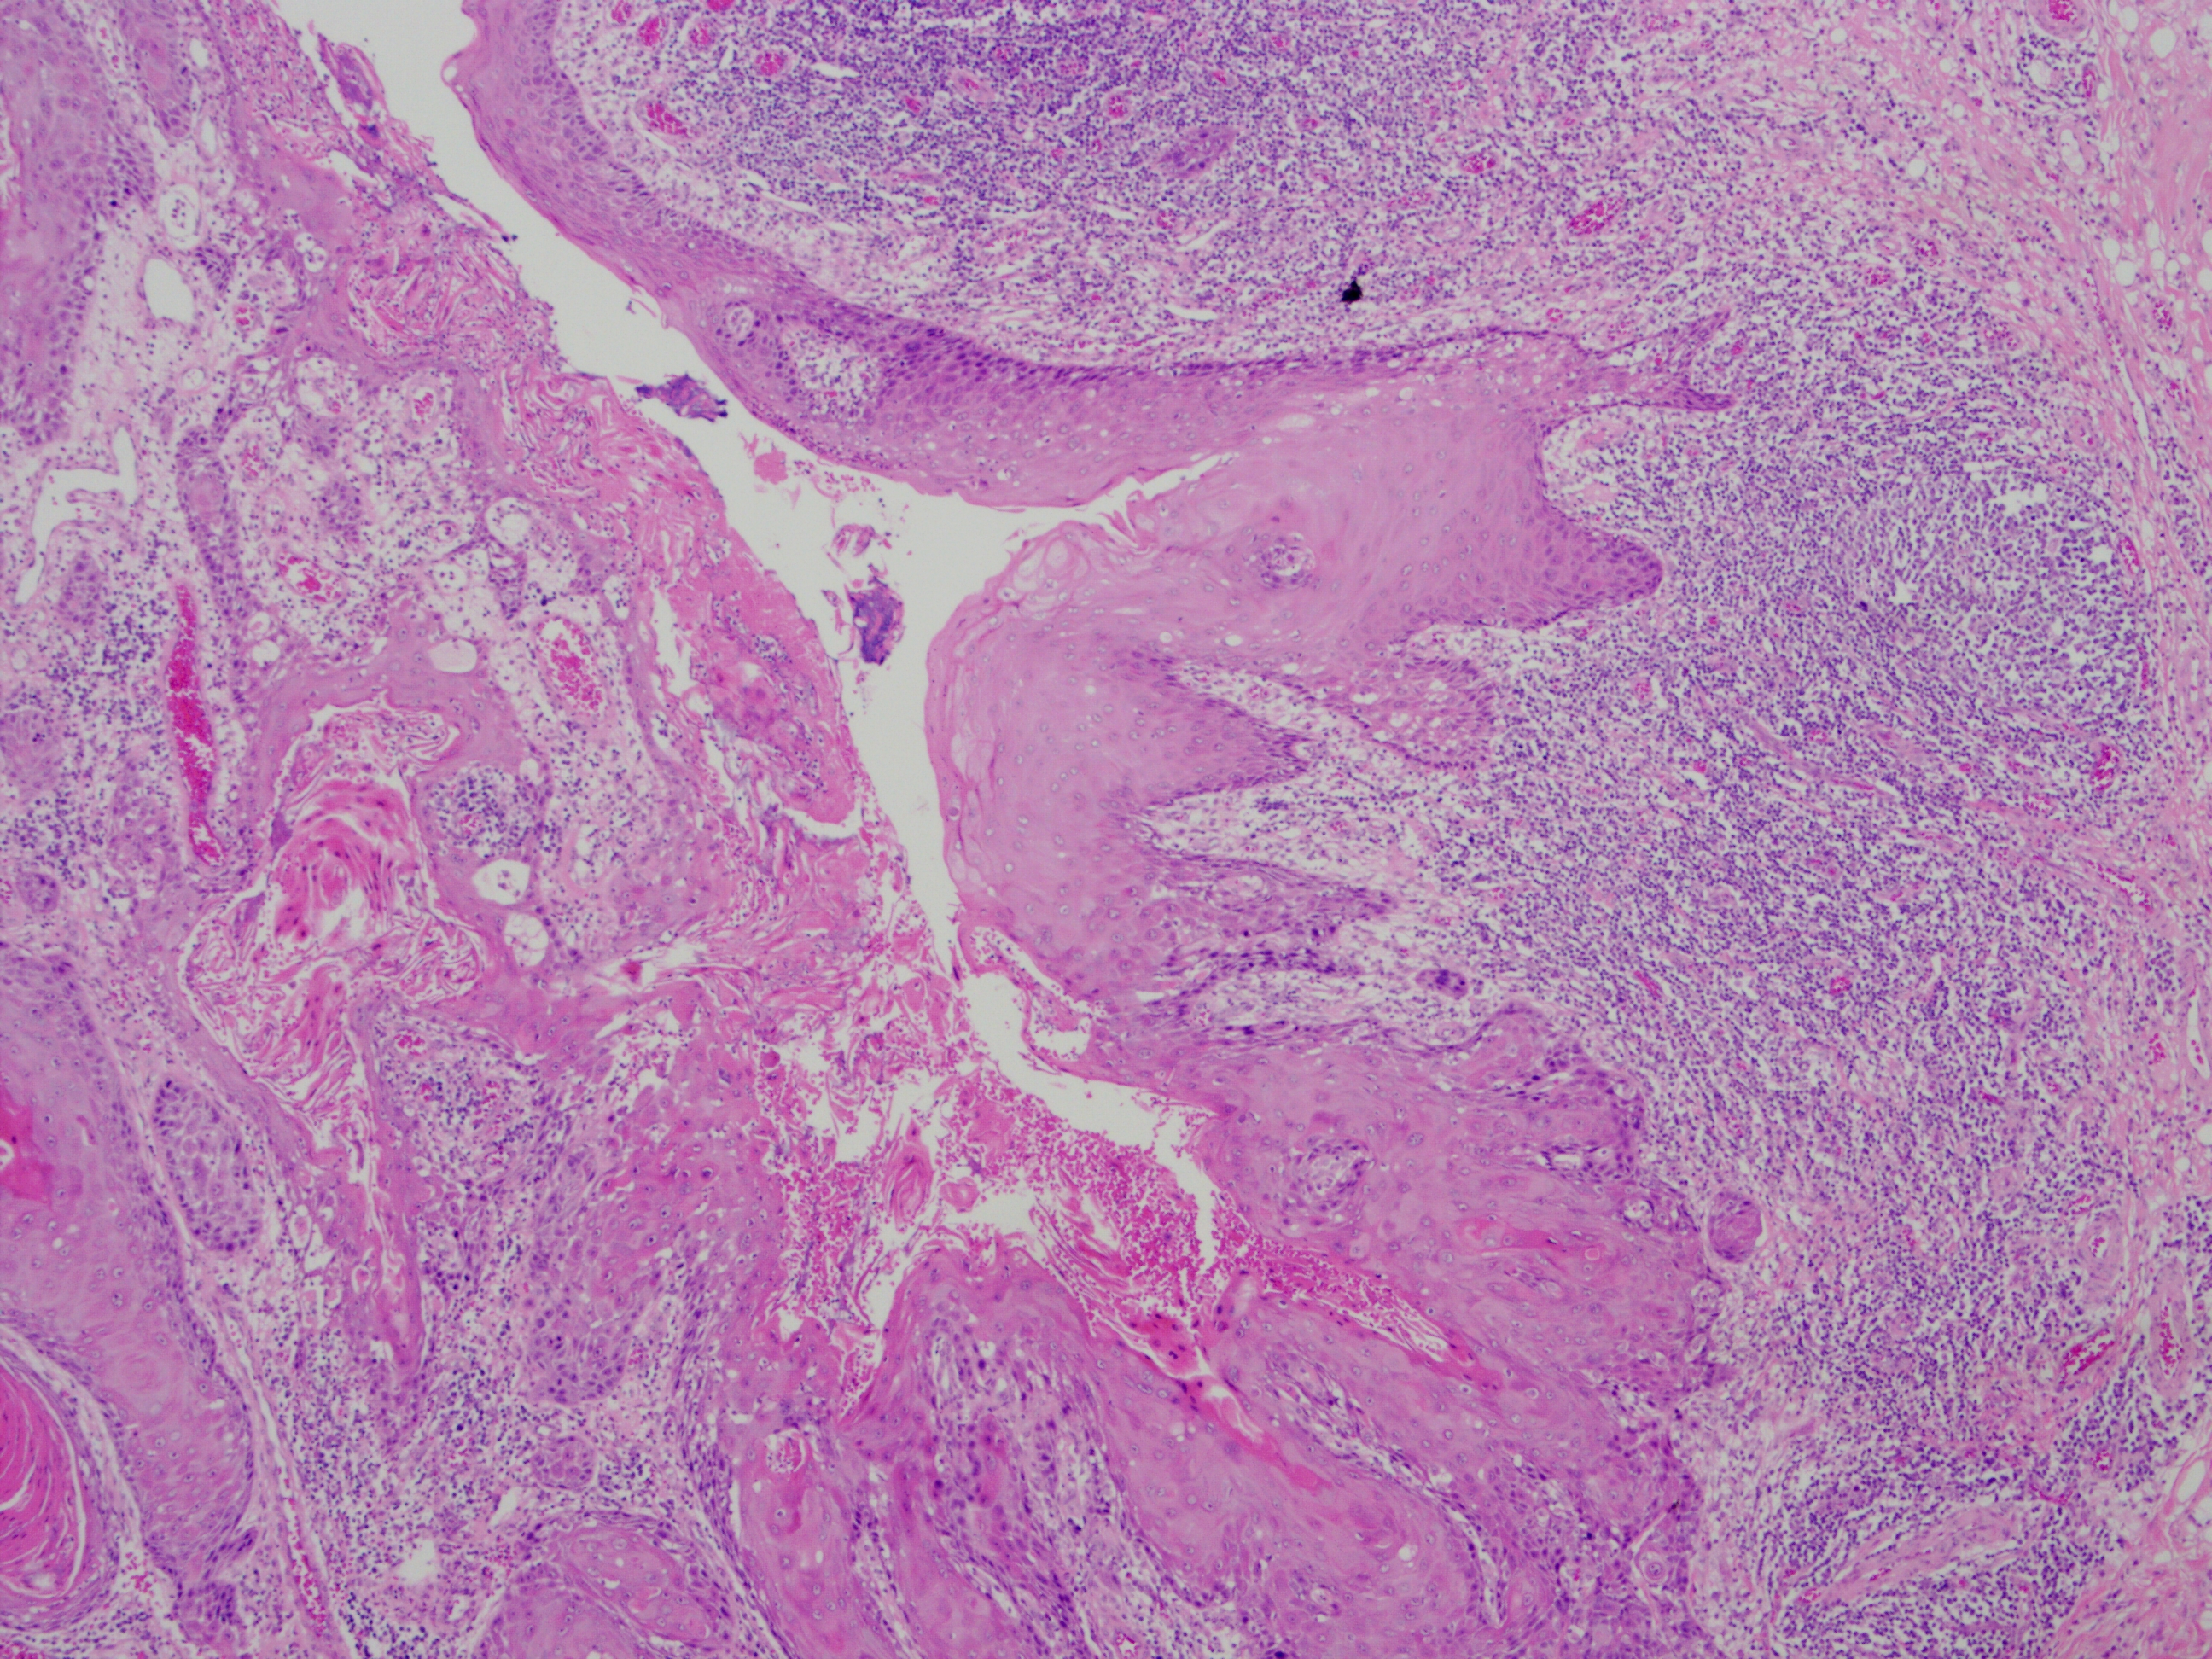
(H&E, original magnification ×40)
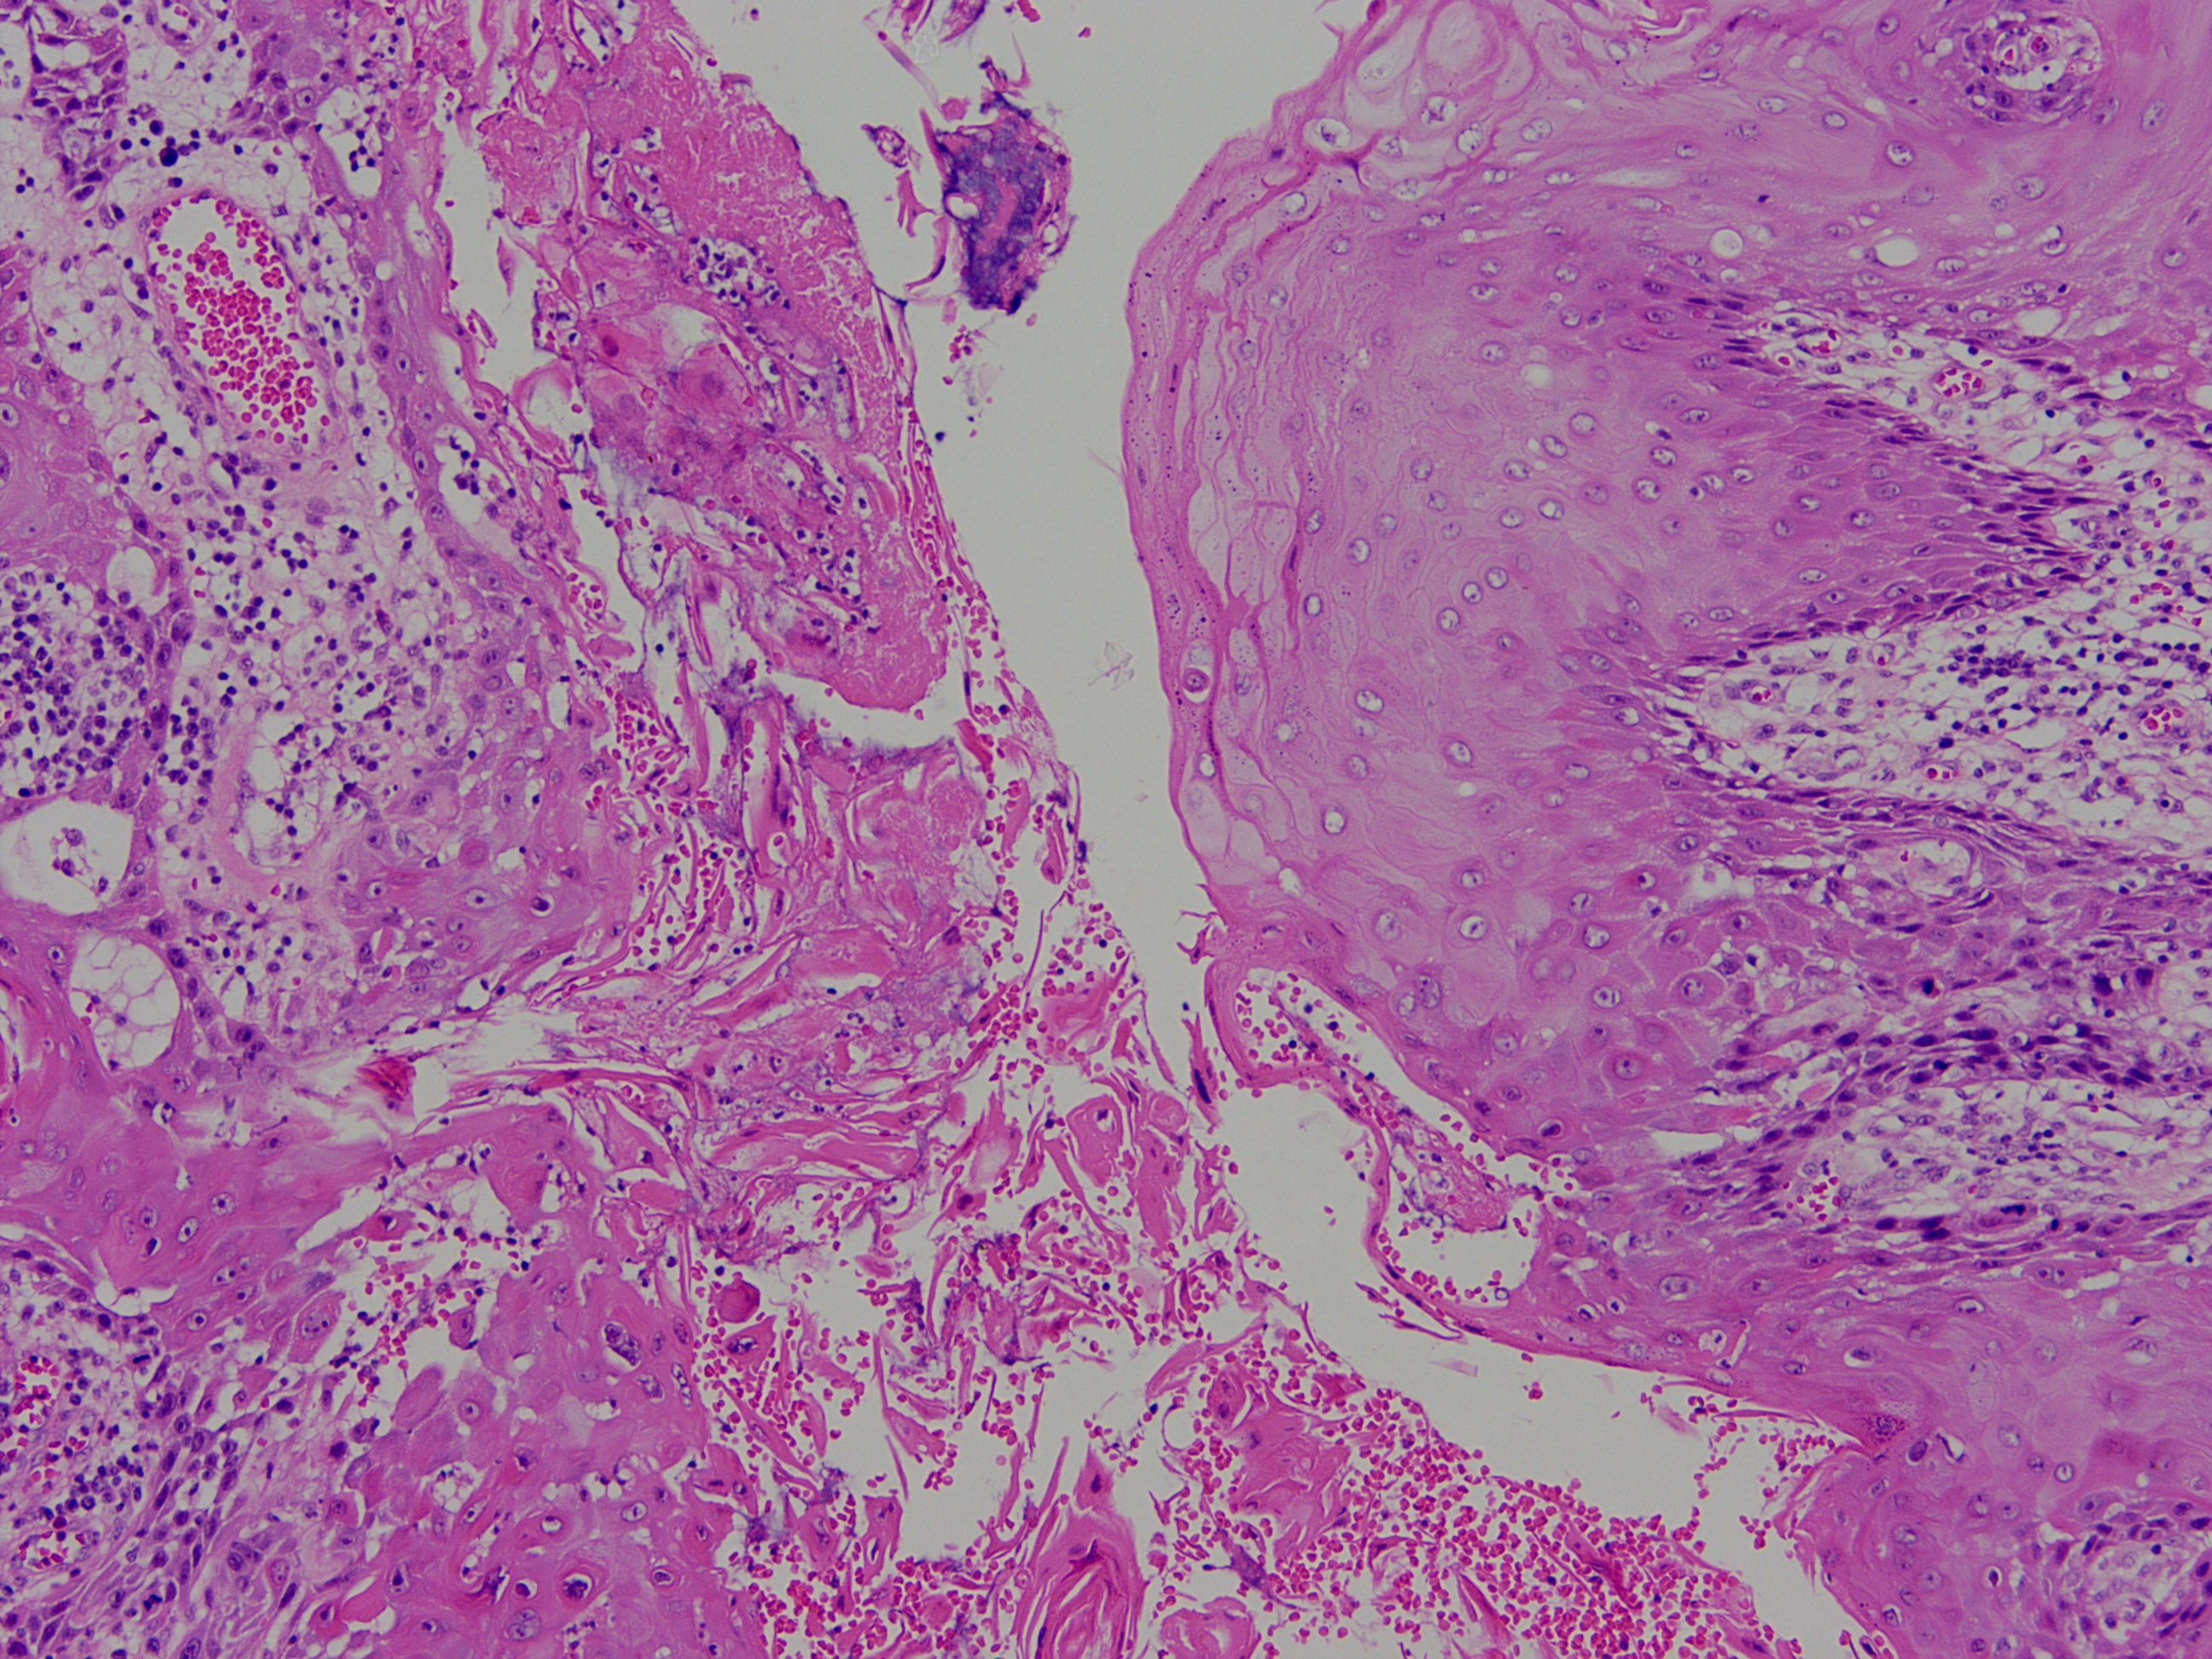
(H&E, original magnification ×100)
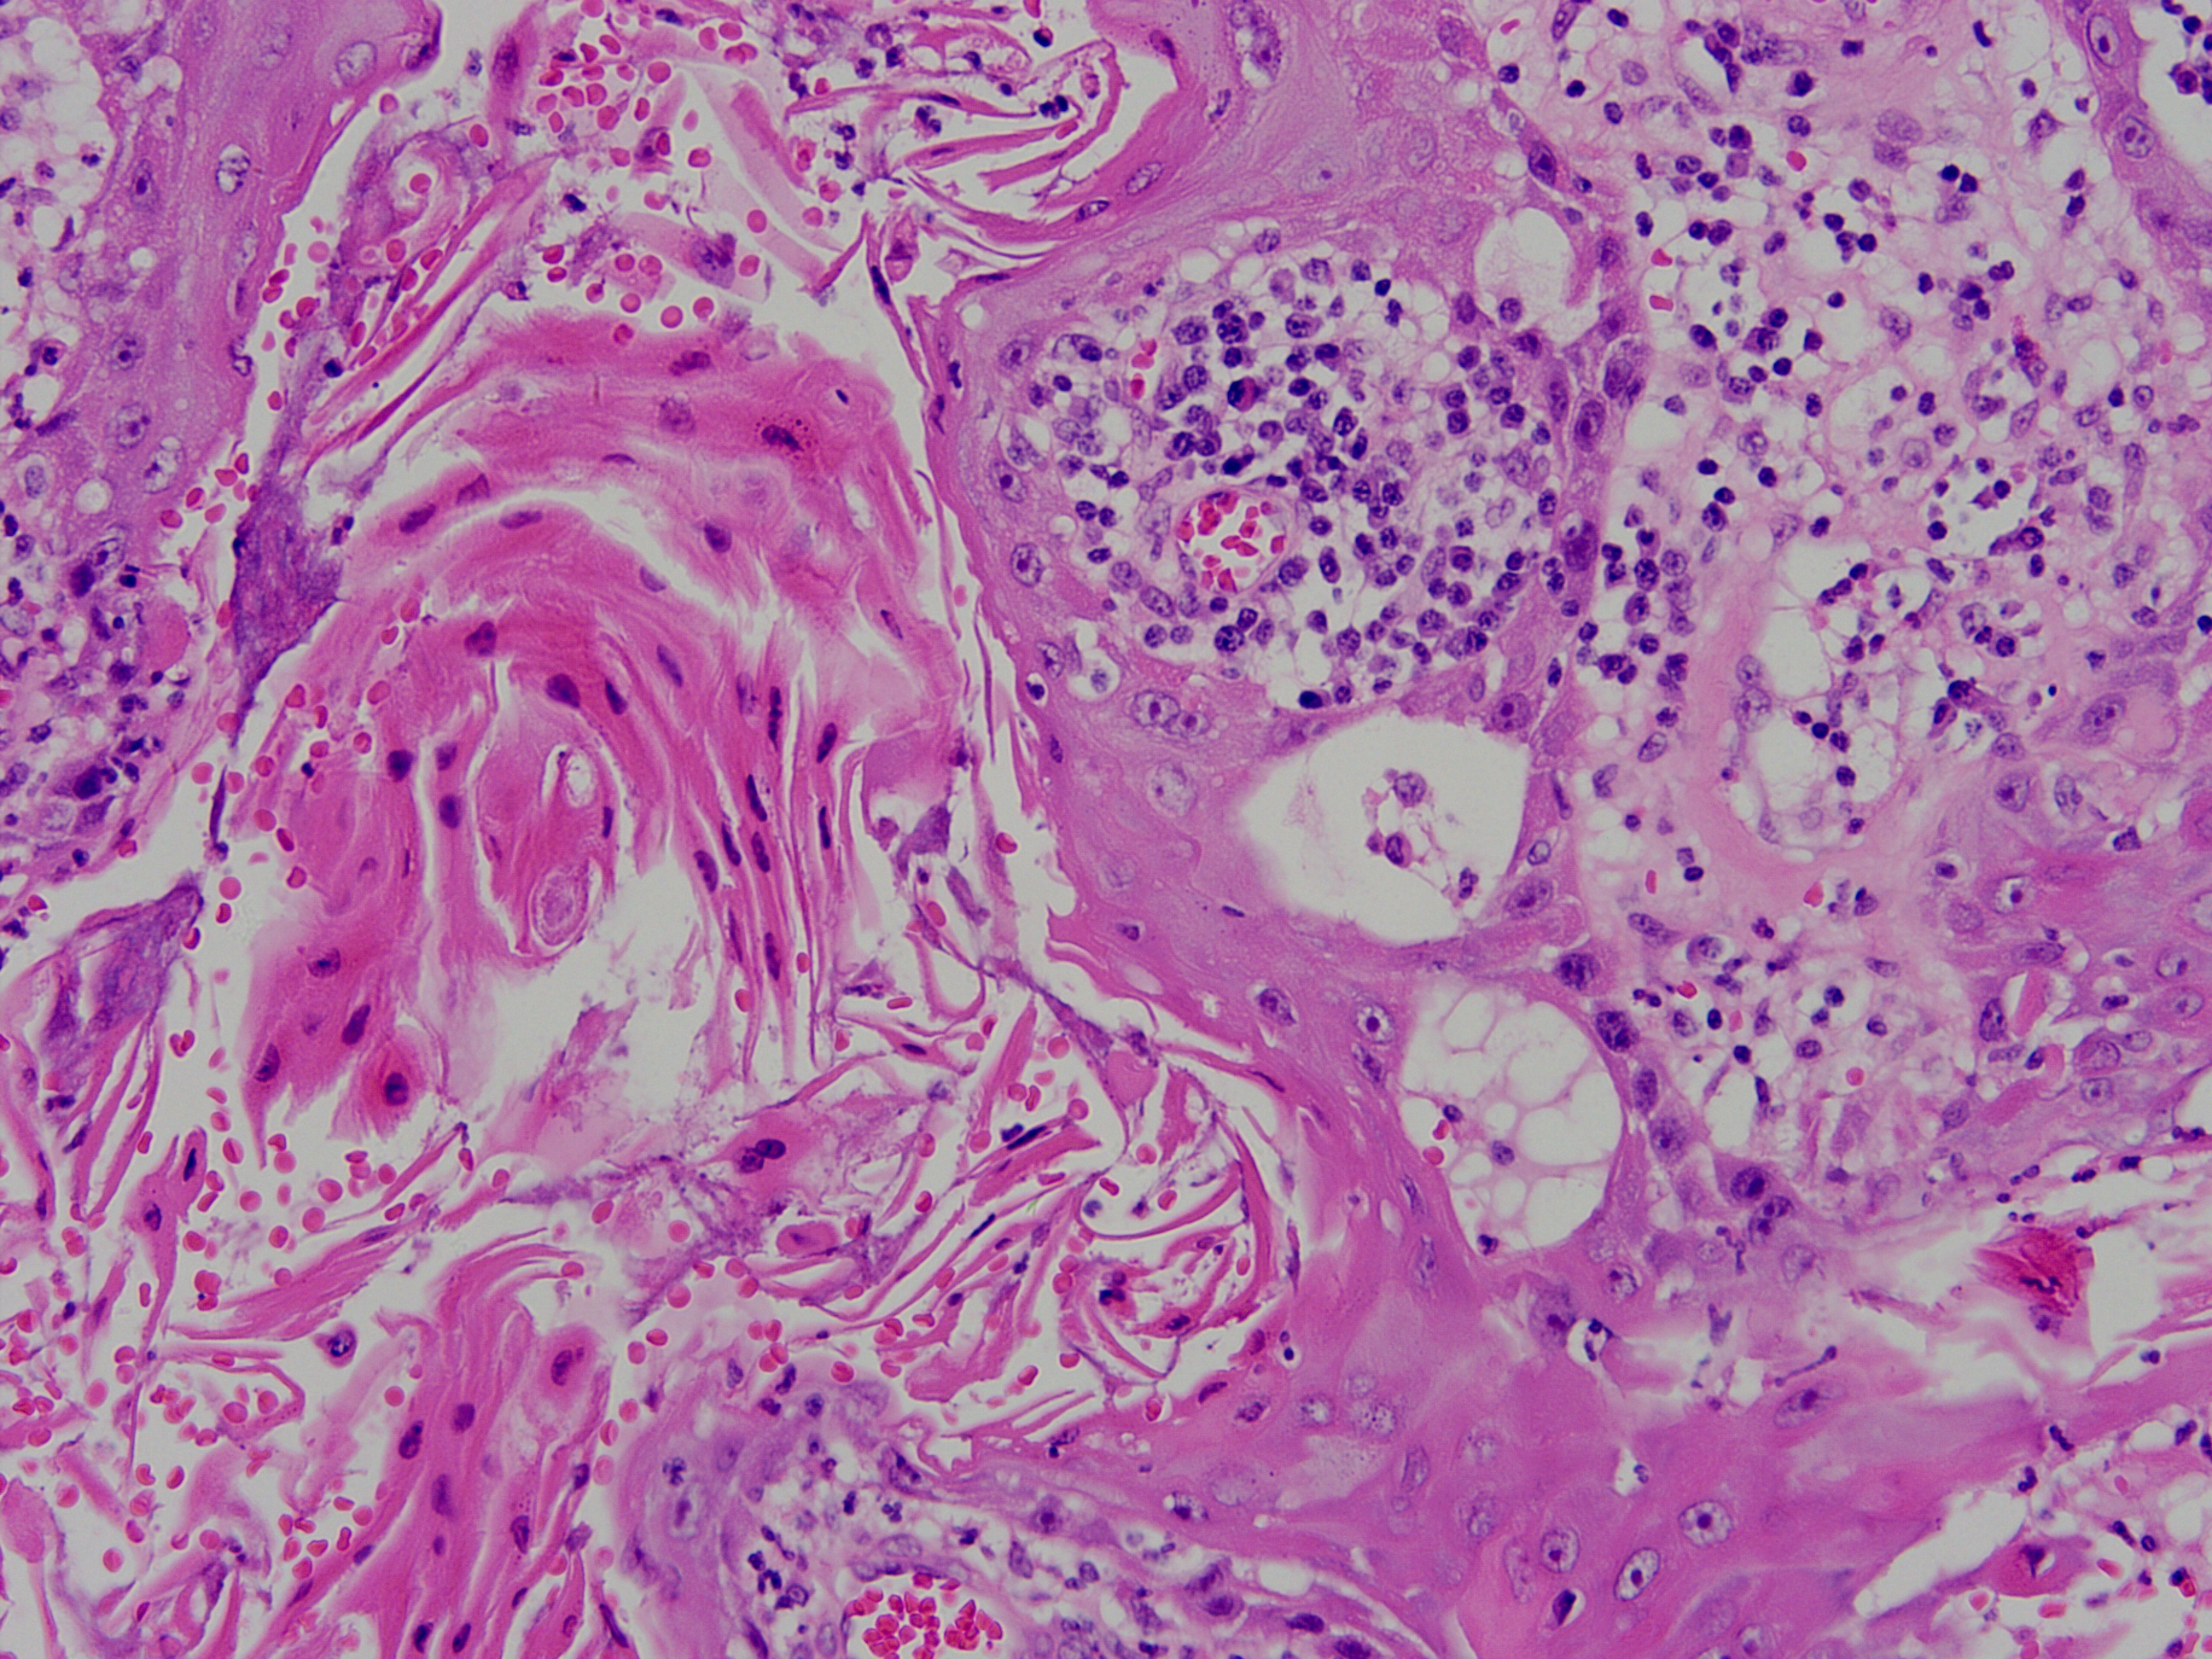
(H&E, original magnification ×200)
H&E-stained tissue from a patient who had surgery for a lesion of the inner cheek. The photos show the lesion.
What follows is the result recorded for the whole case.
The tumor was diagnosed as moderately differentiated oral squamous cell carcinoma.